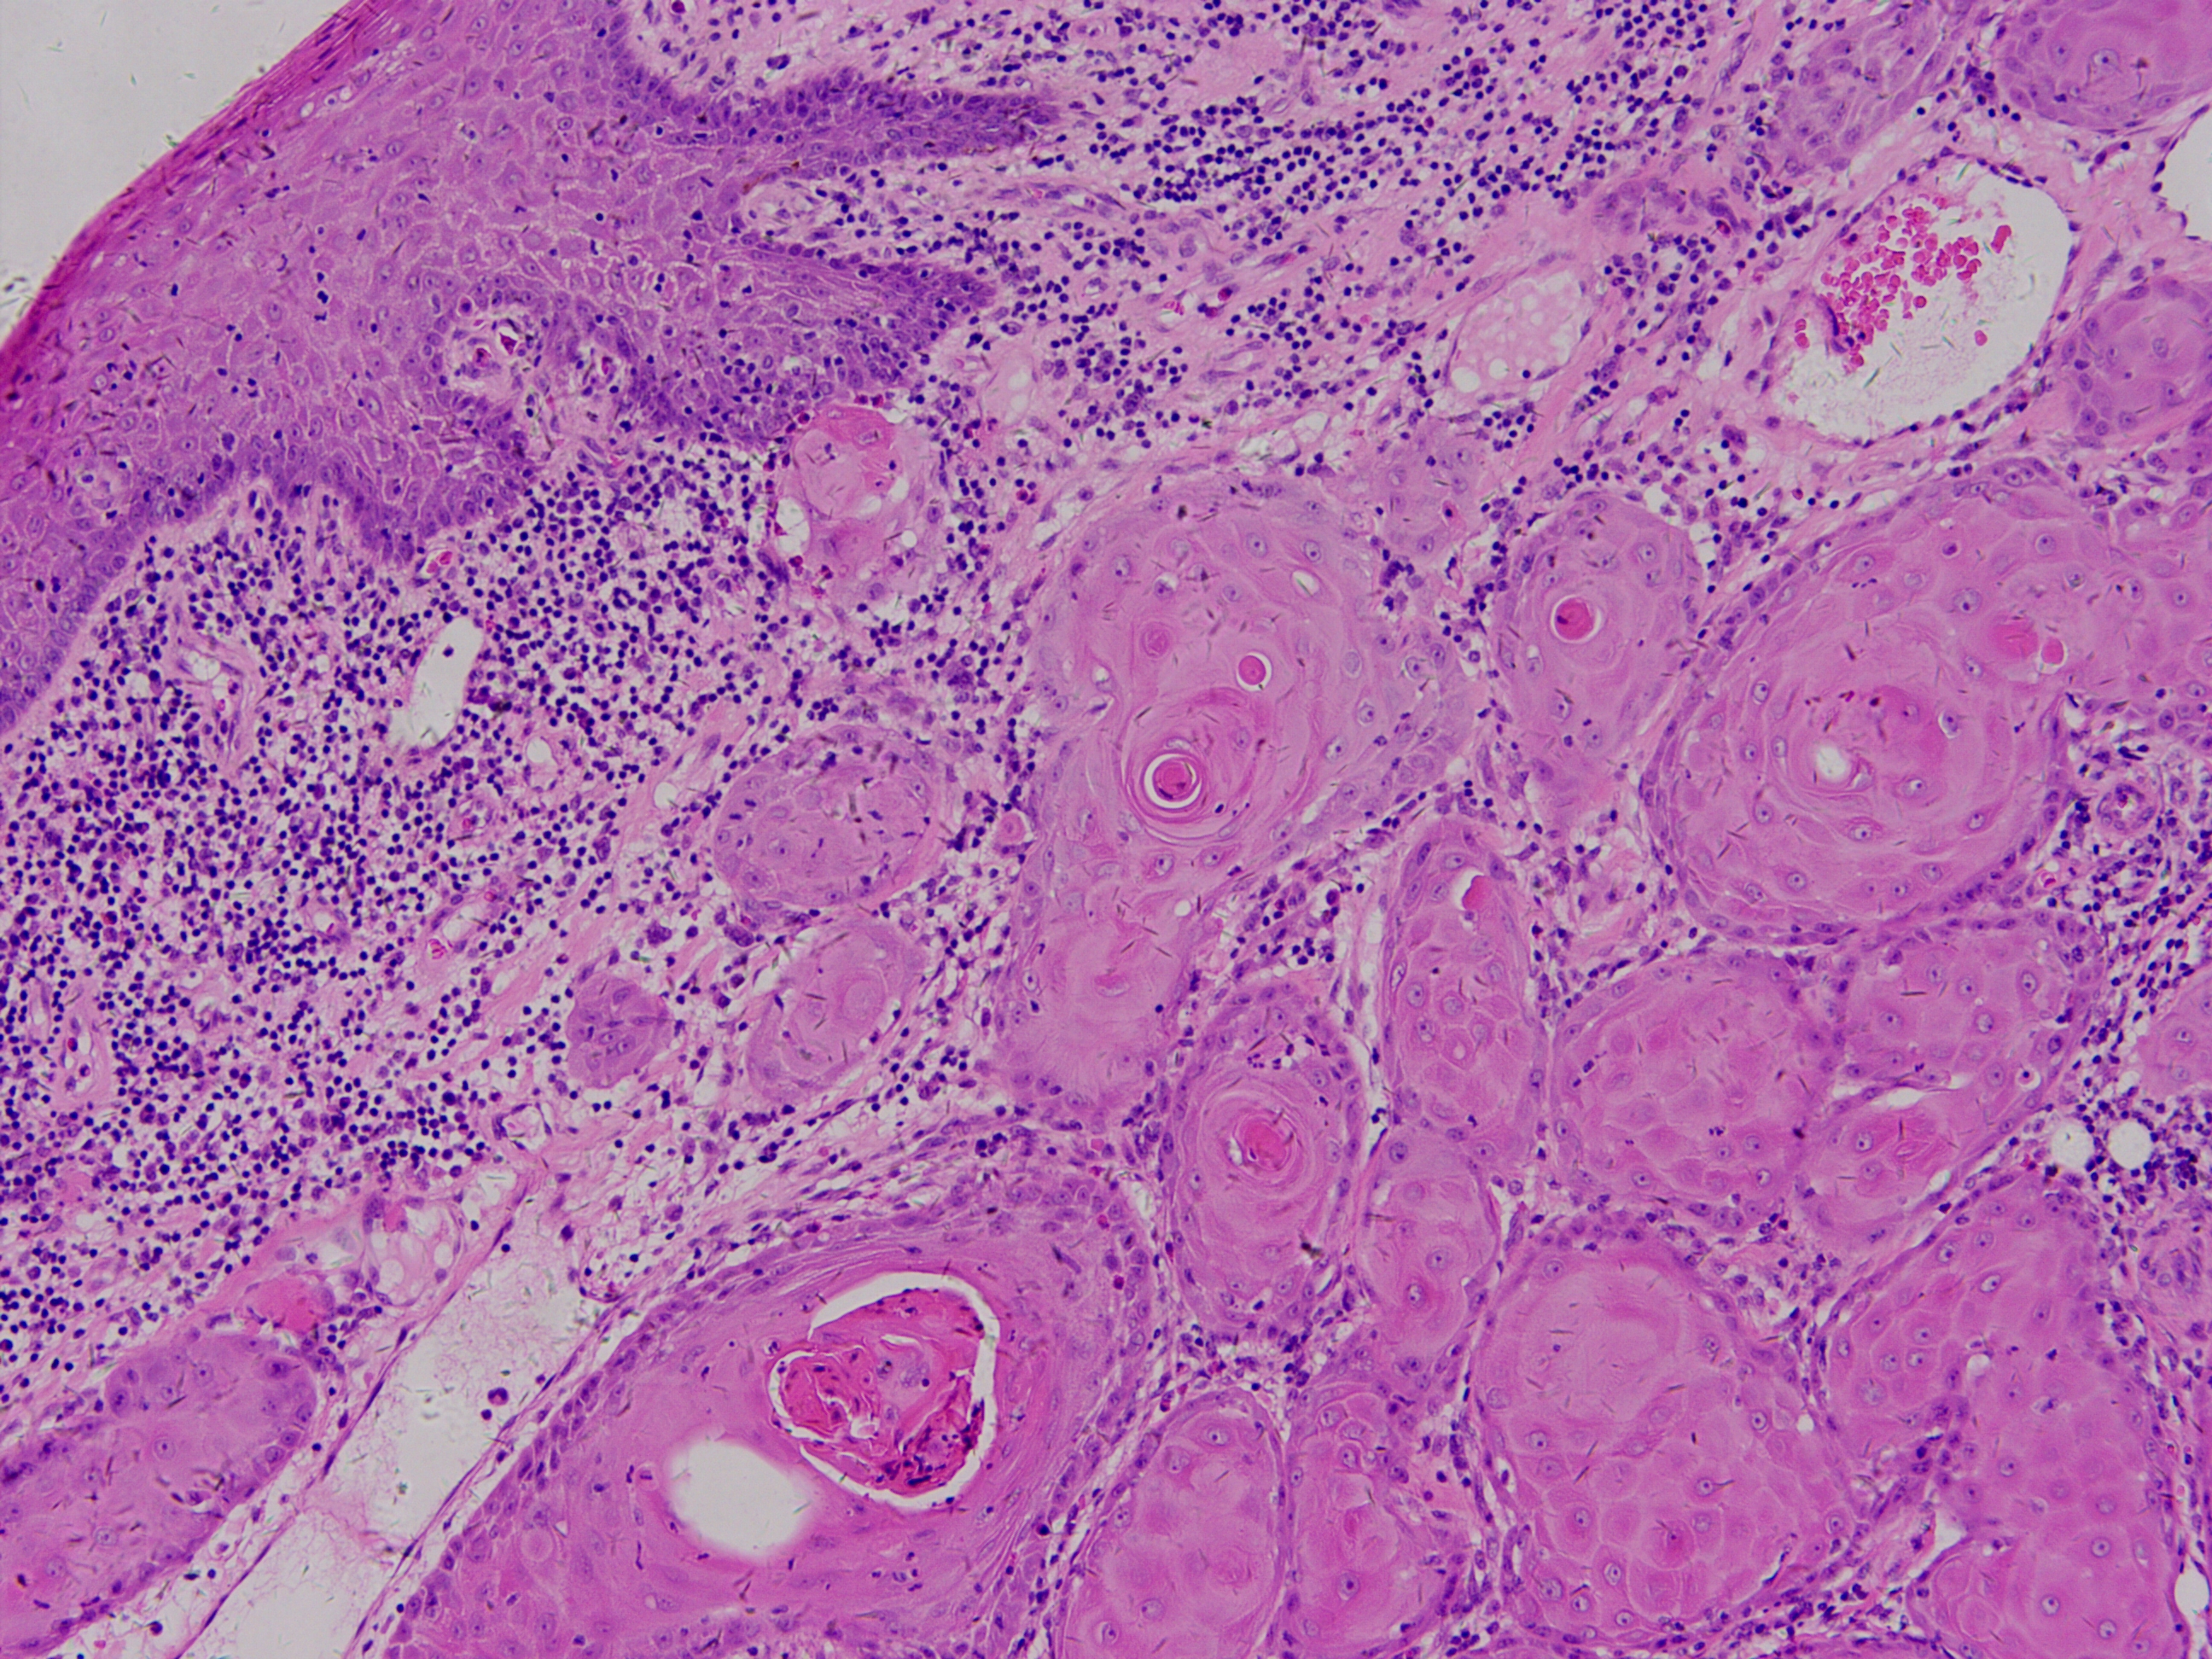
(H&E, original magnification ×100)
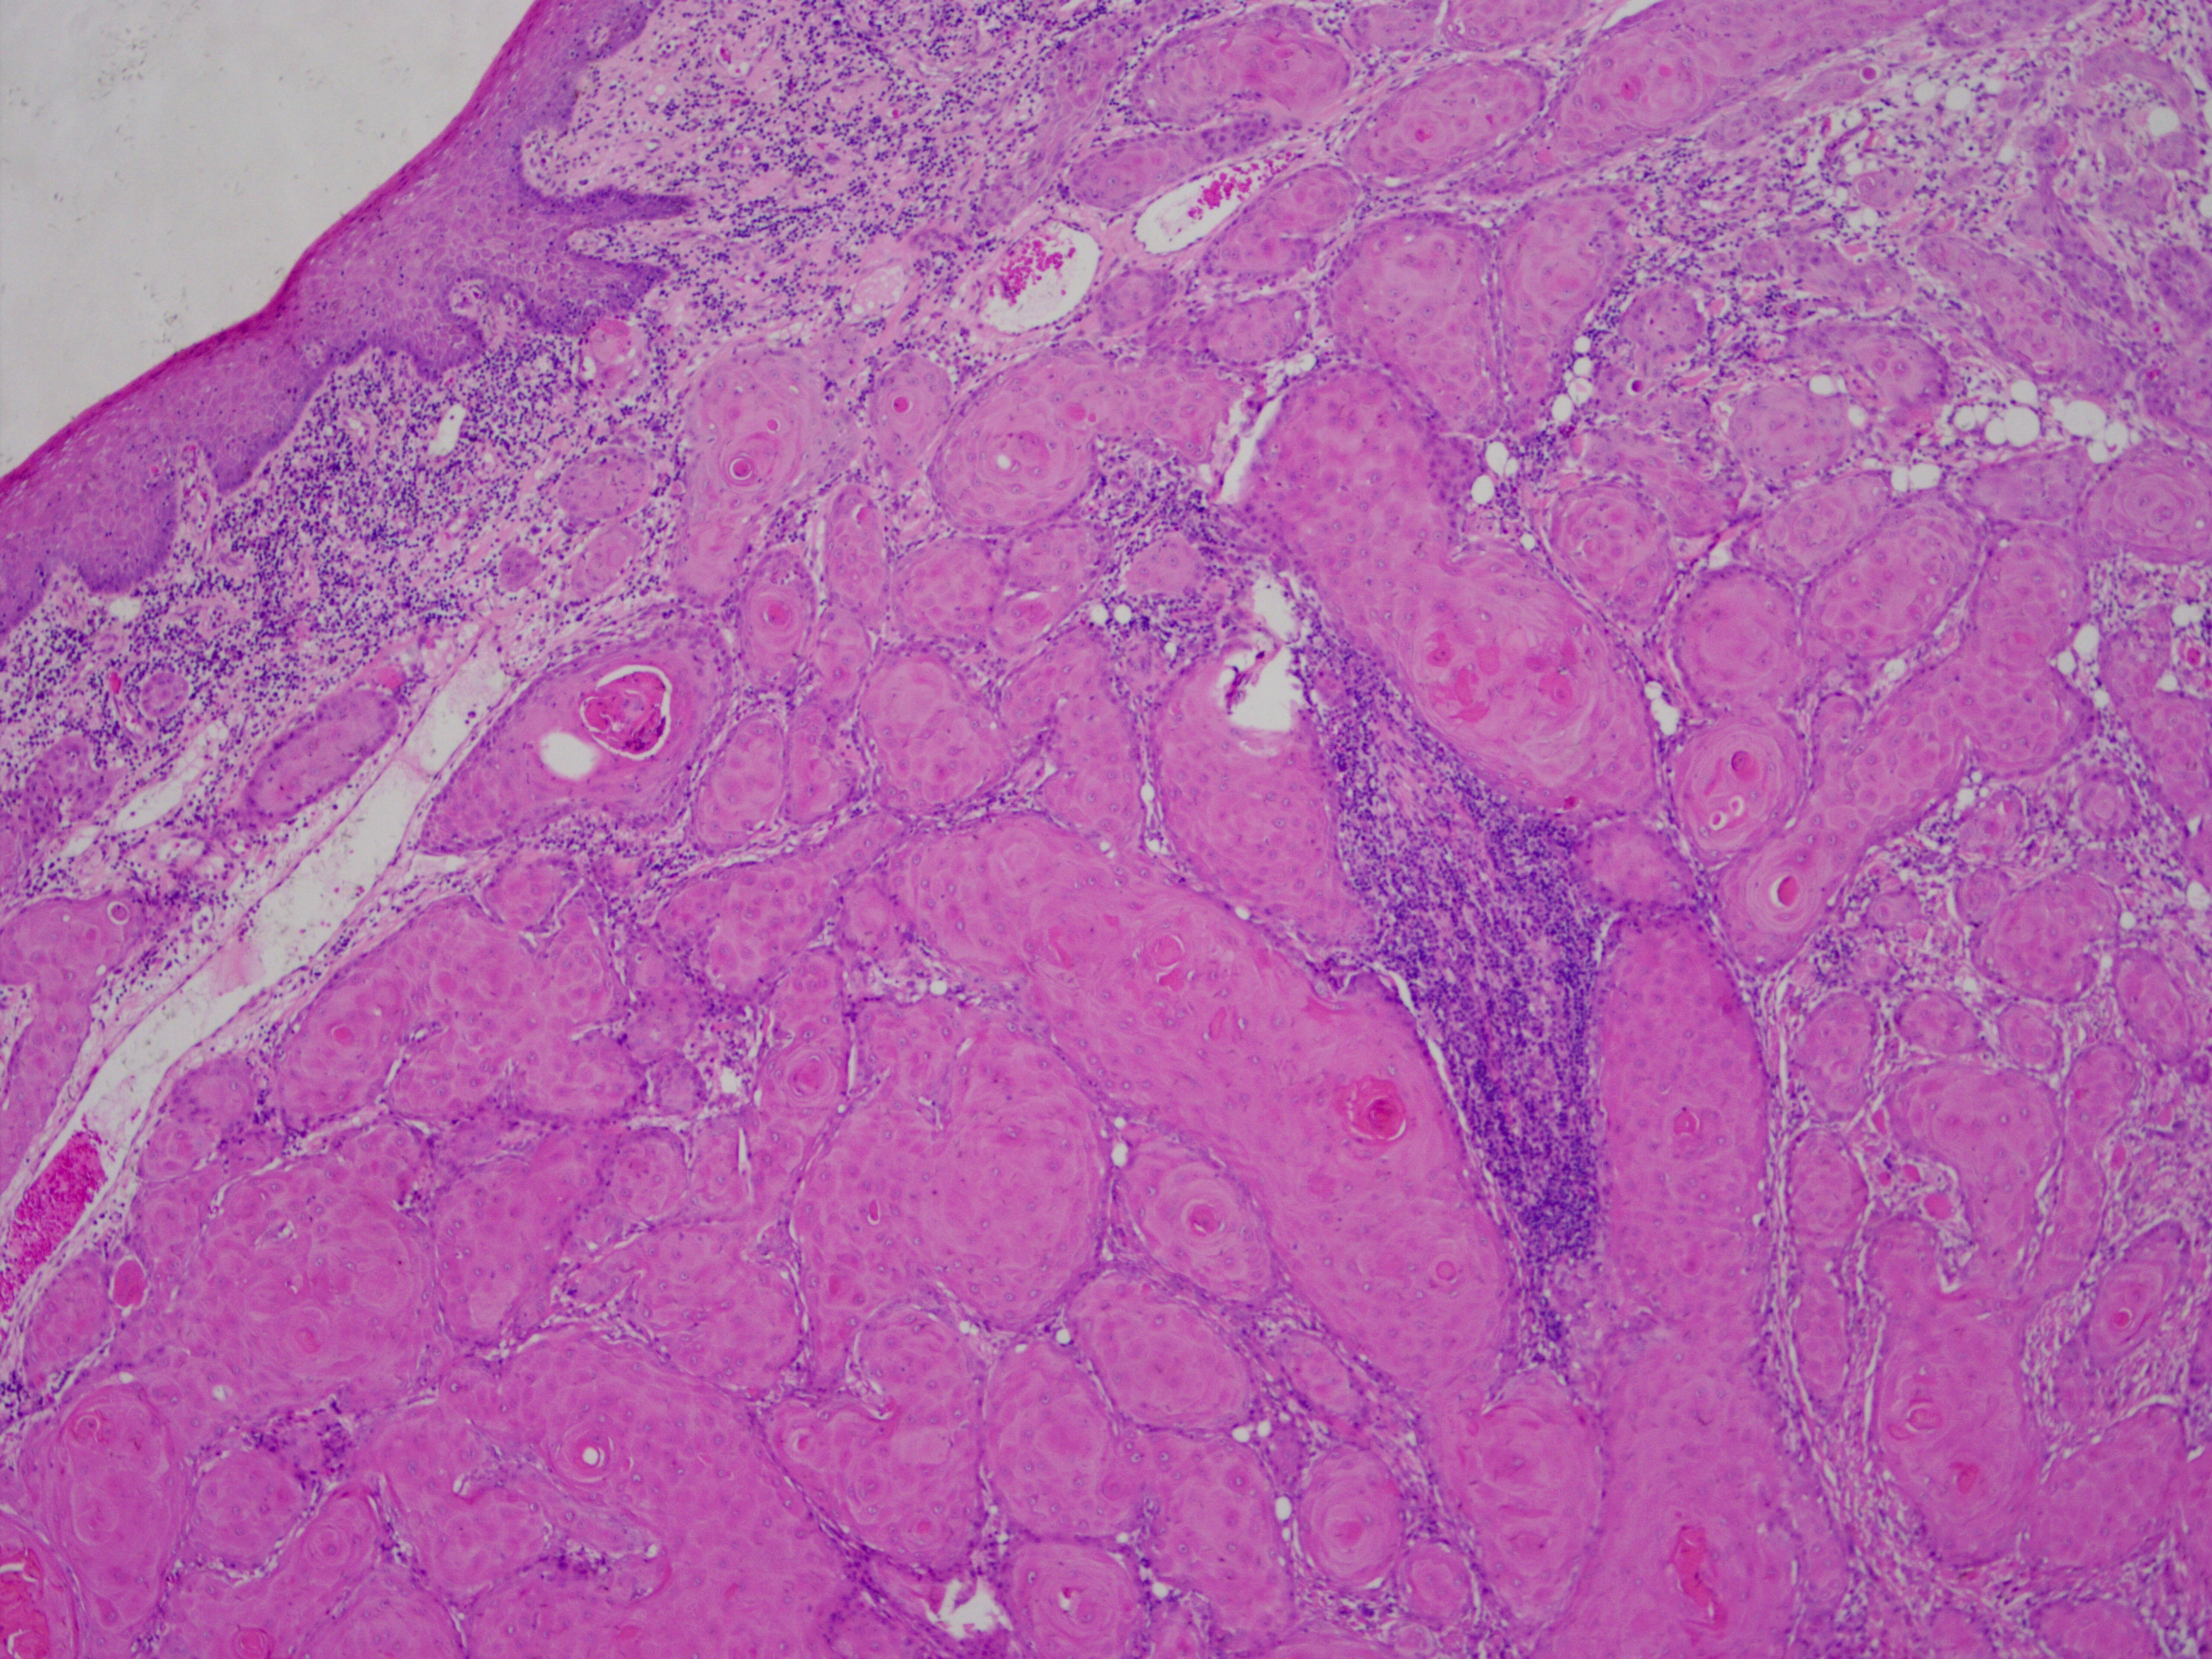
(H&E, original magnification ×40)
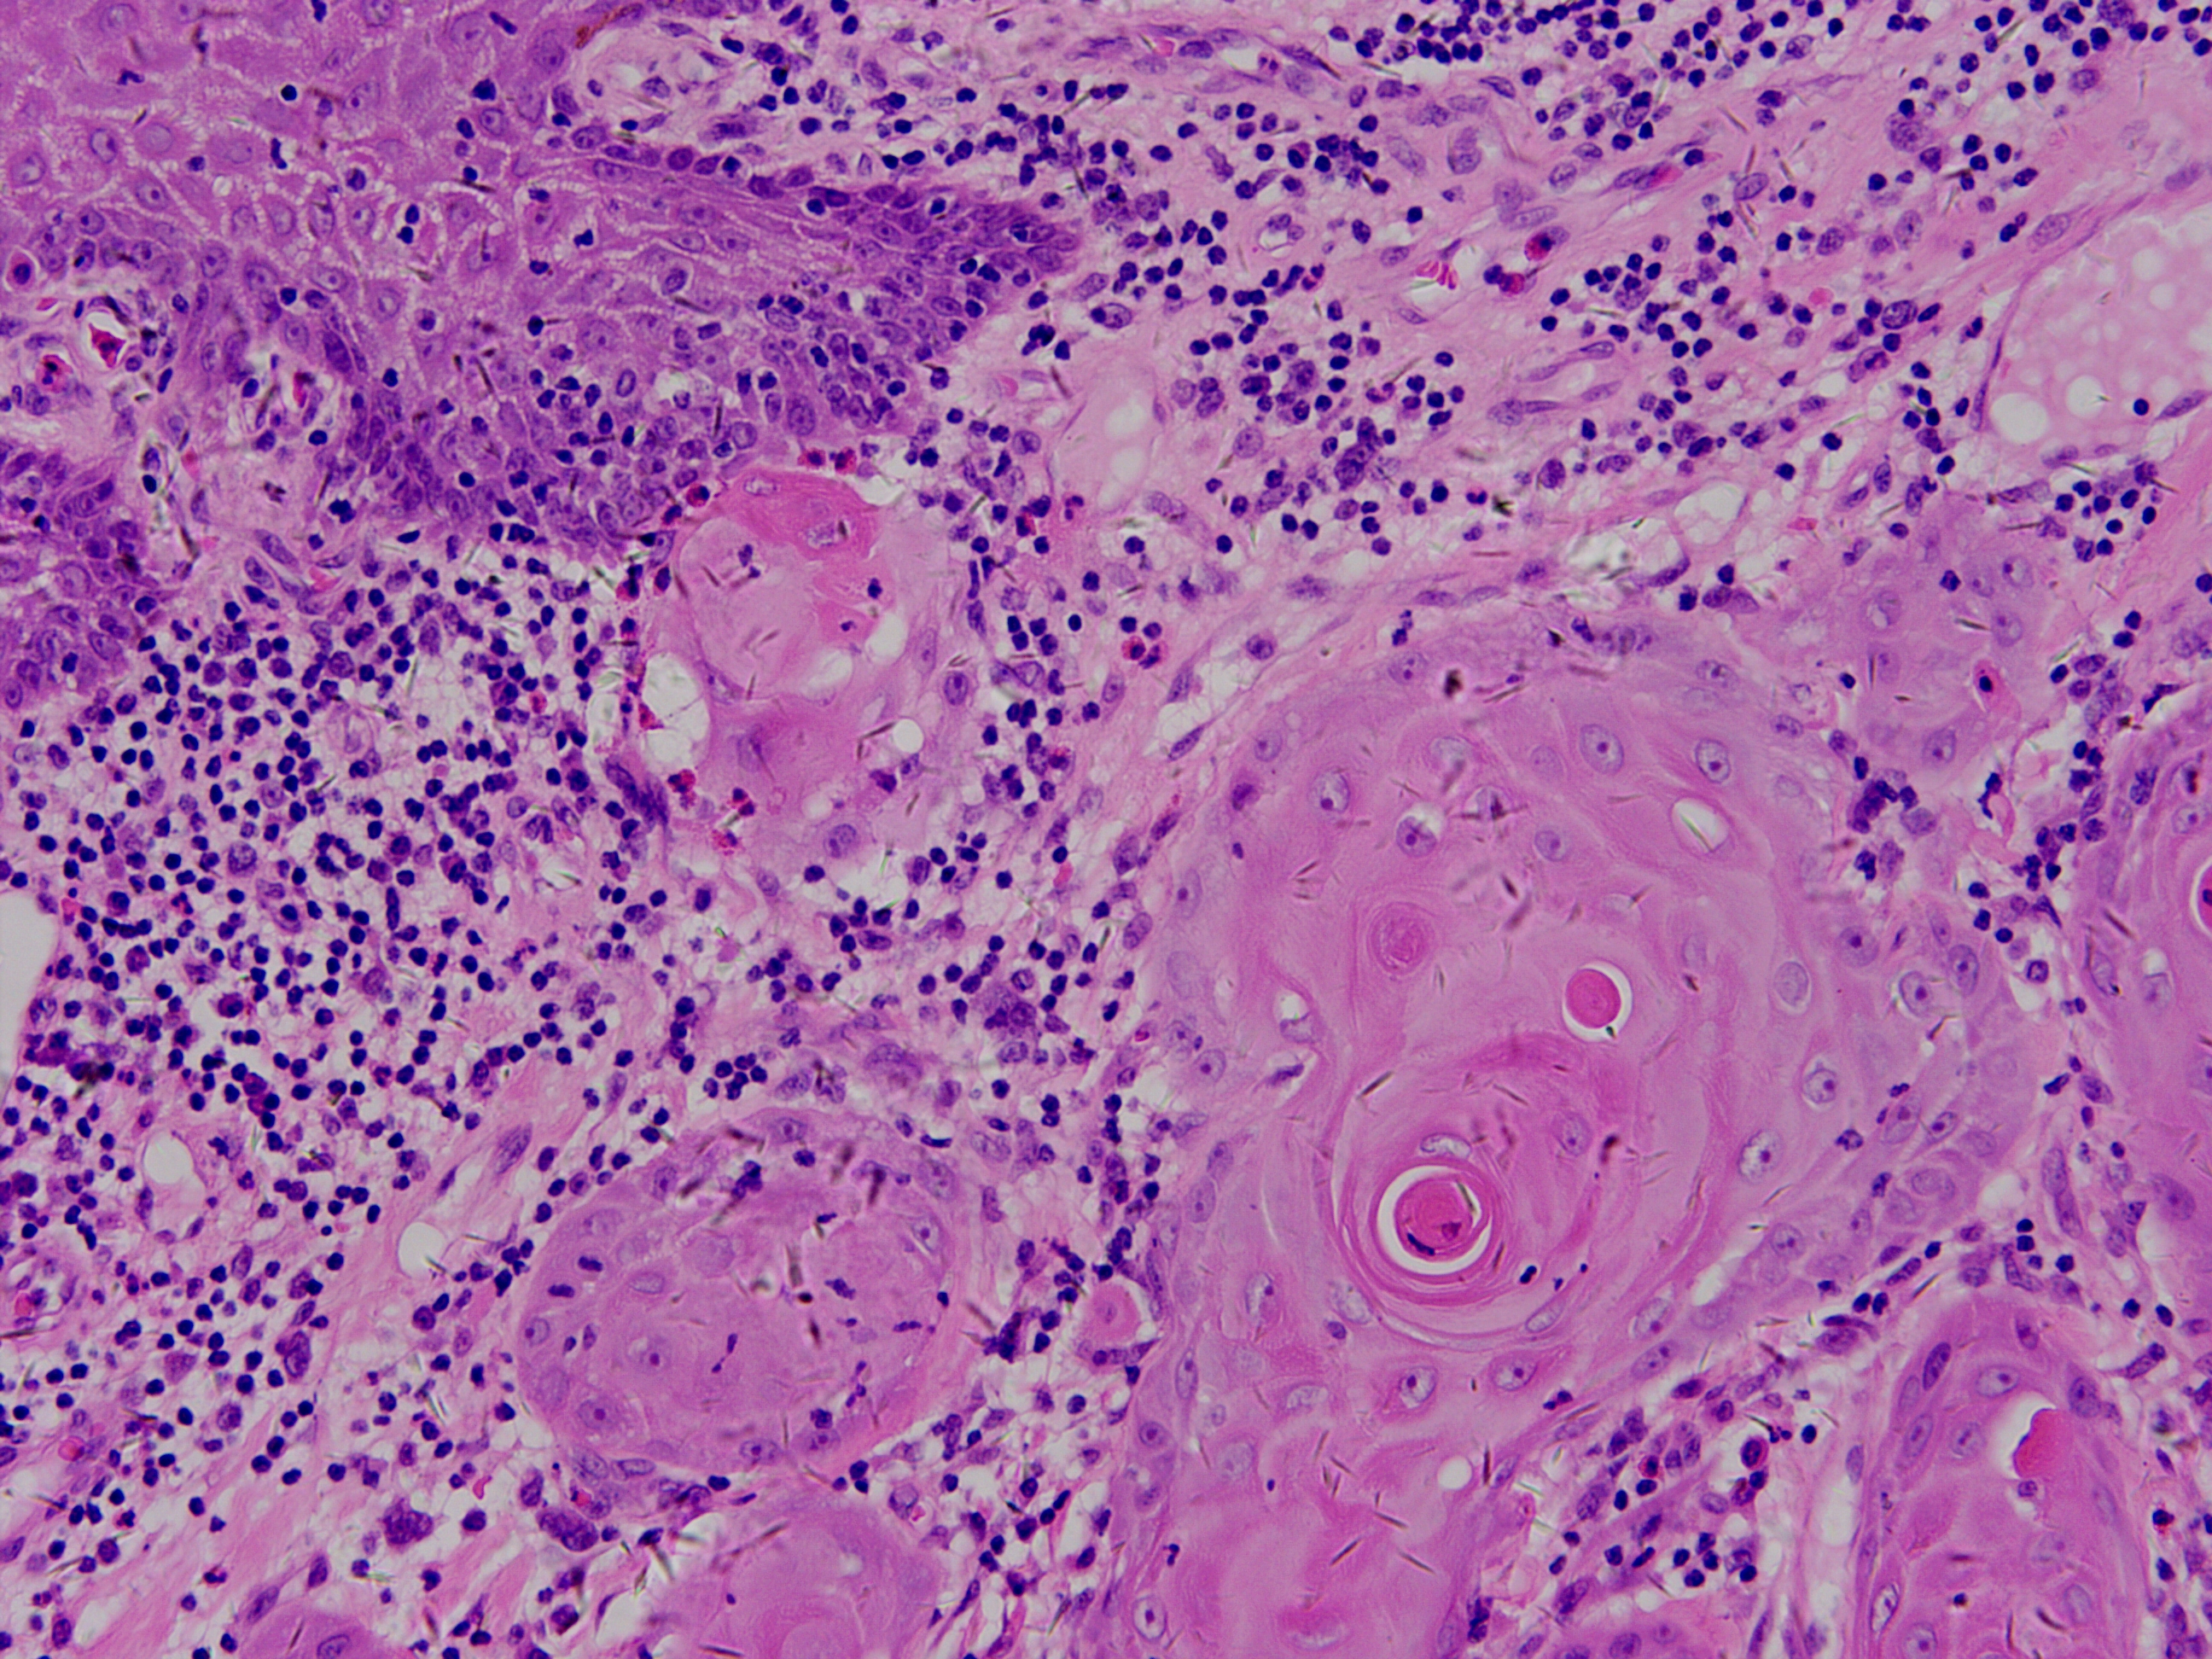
(H&E, original magnification ×200)
Three microscope photos: a lesion removed from the tongue, stained with H&E, showing the lesion.
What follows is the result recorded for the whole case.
The recorded diagnosis is moderately differentiated squamous cell carcinoma (G2).